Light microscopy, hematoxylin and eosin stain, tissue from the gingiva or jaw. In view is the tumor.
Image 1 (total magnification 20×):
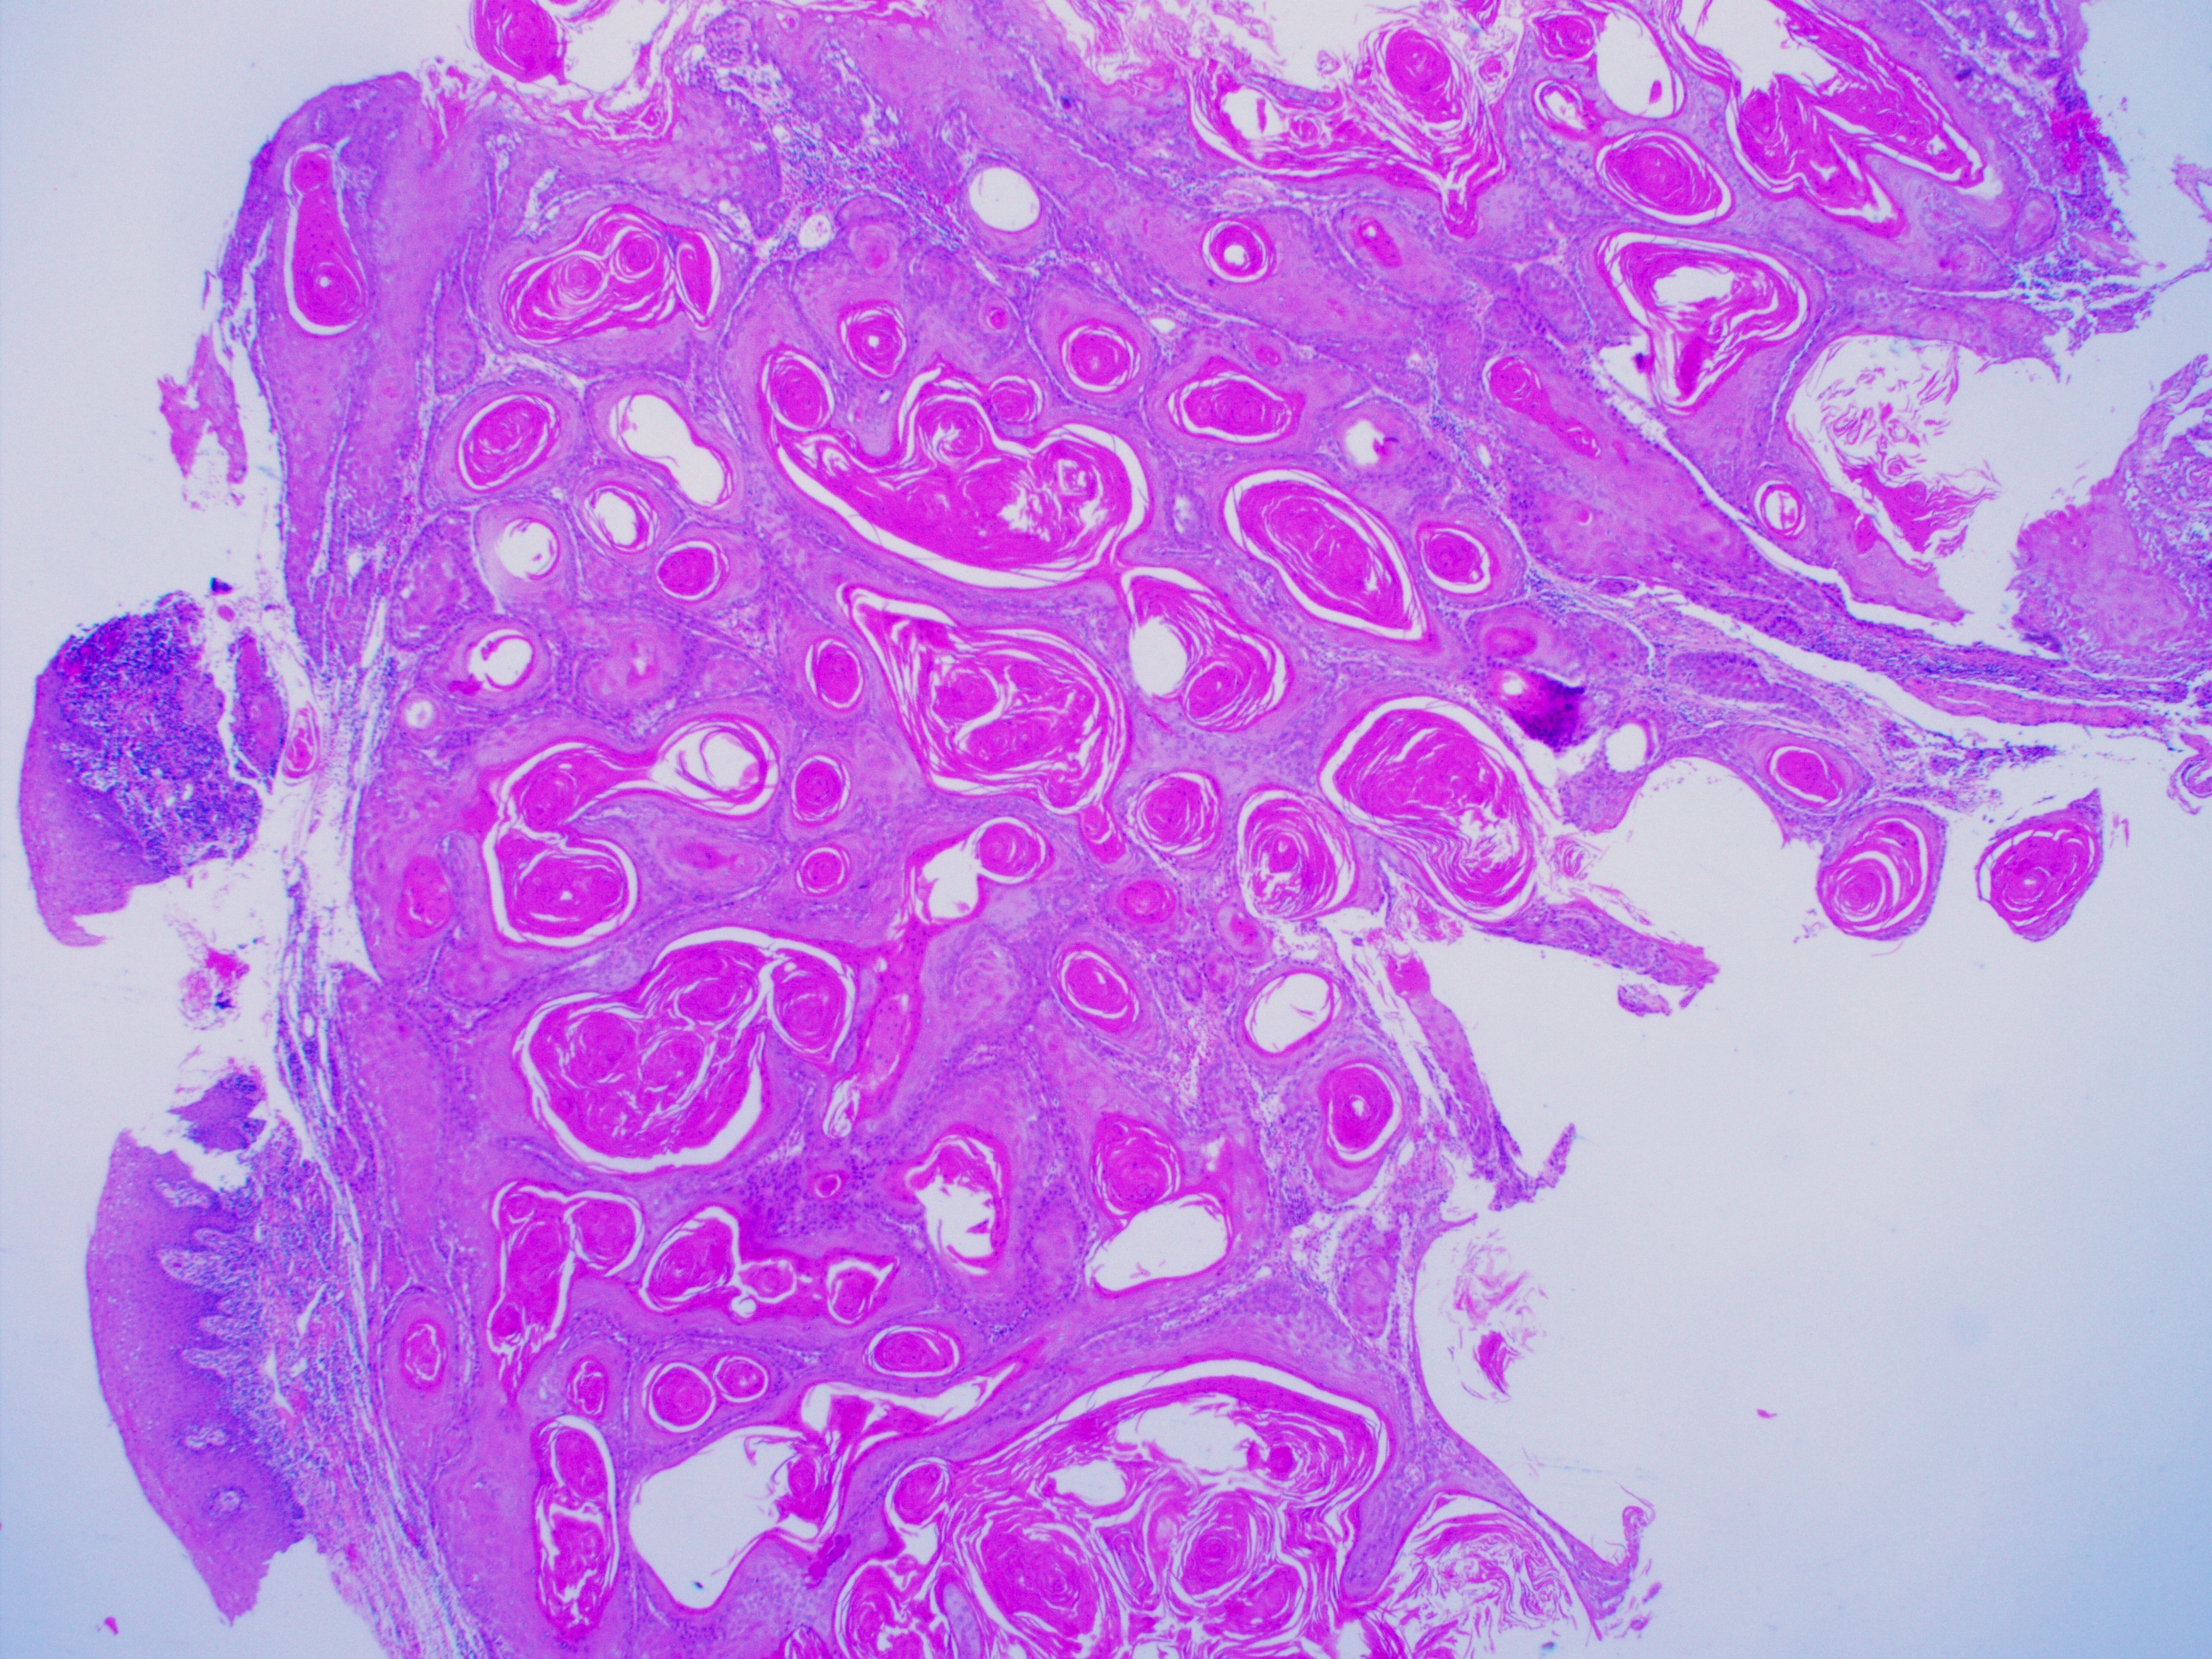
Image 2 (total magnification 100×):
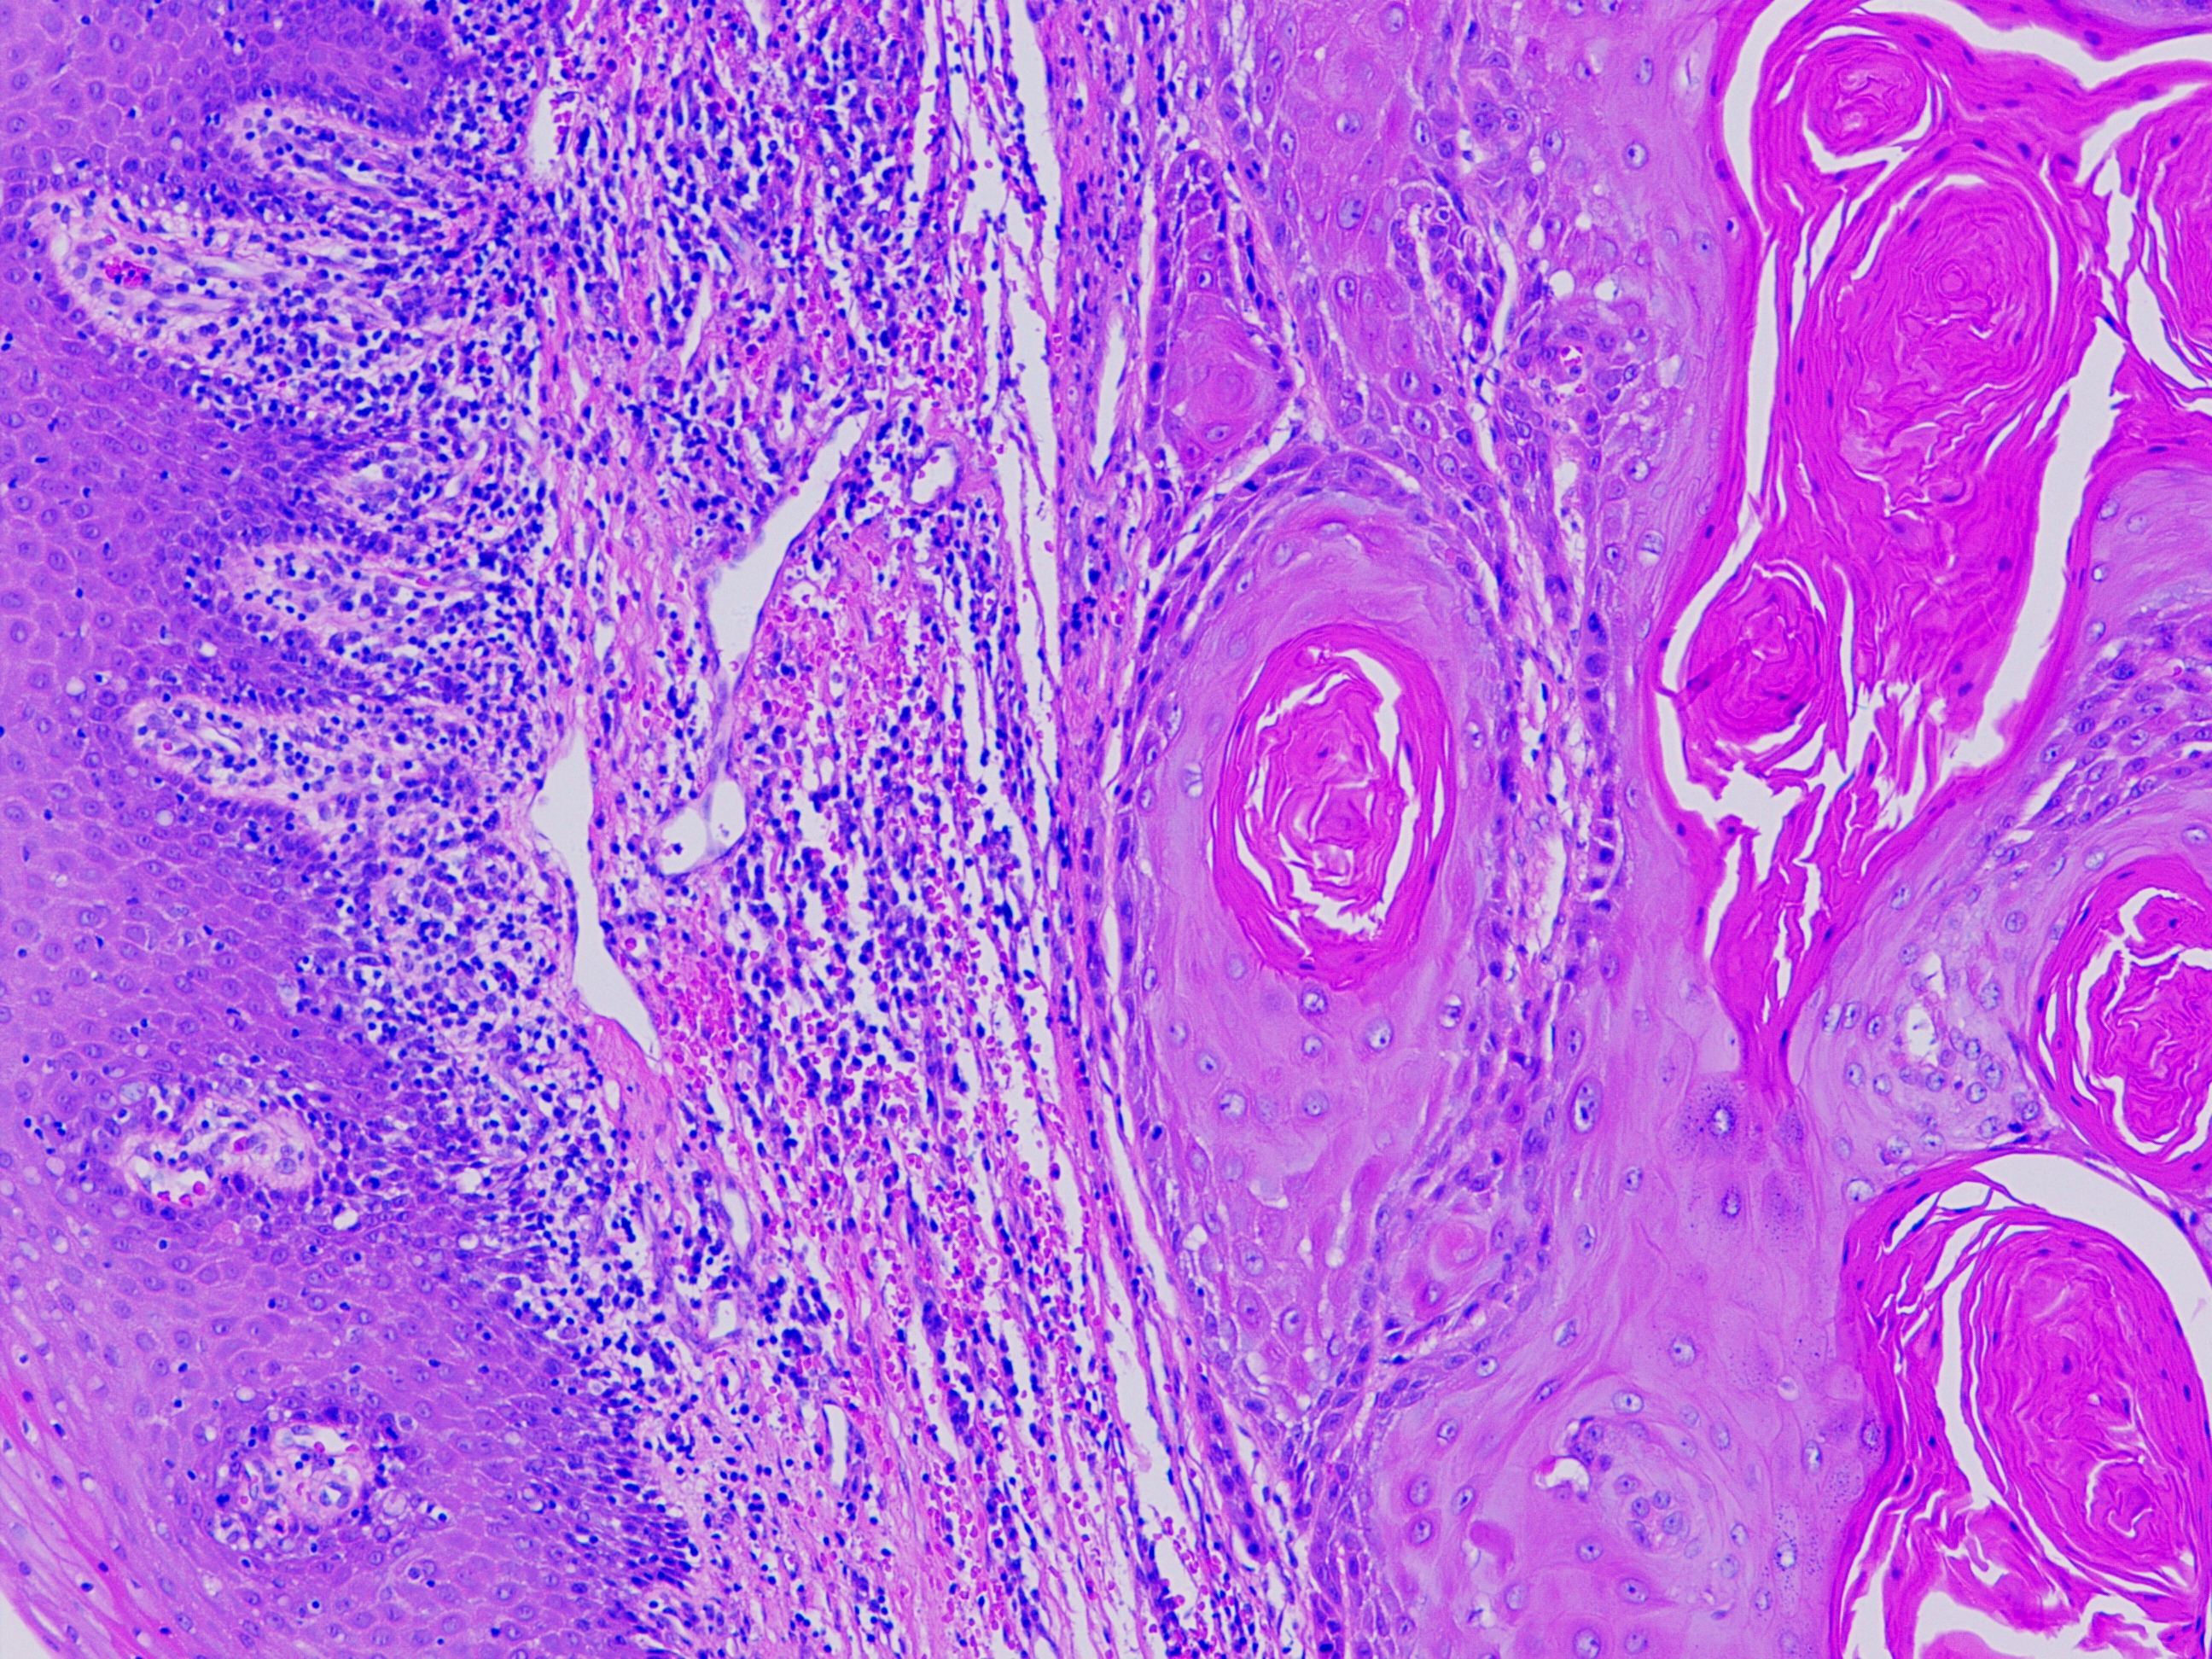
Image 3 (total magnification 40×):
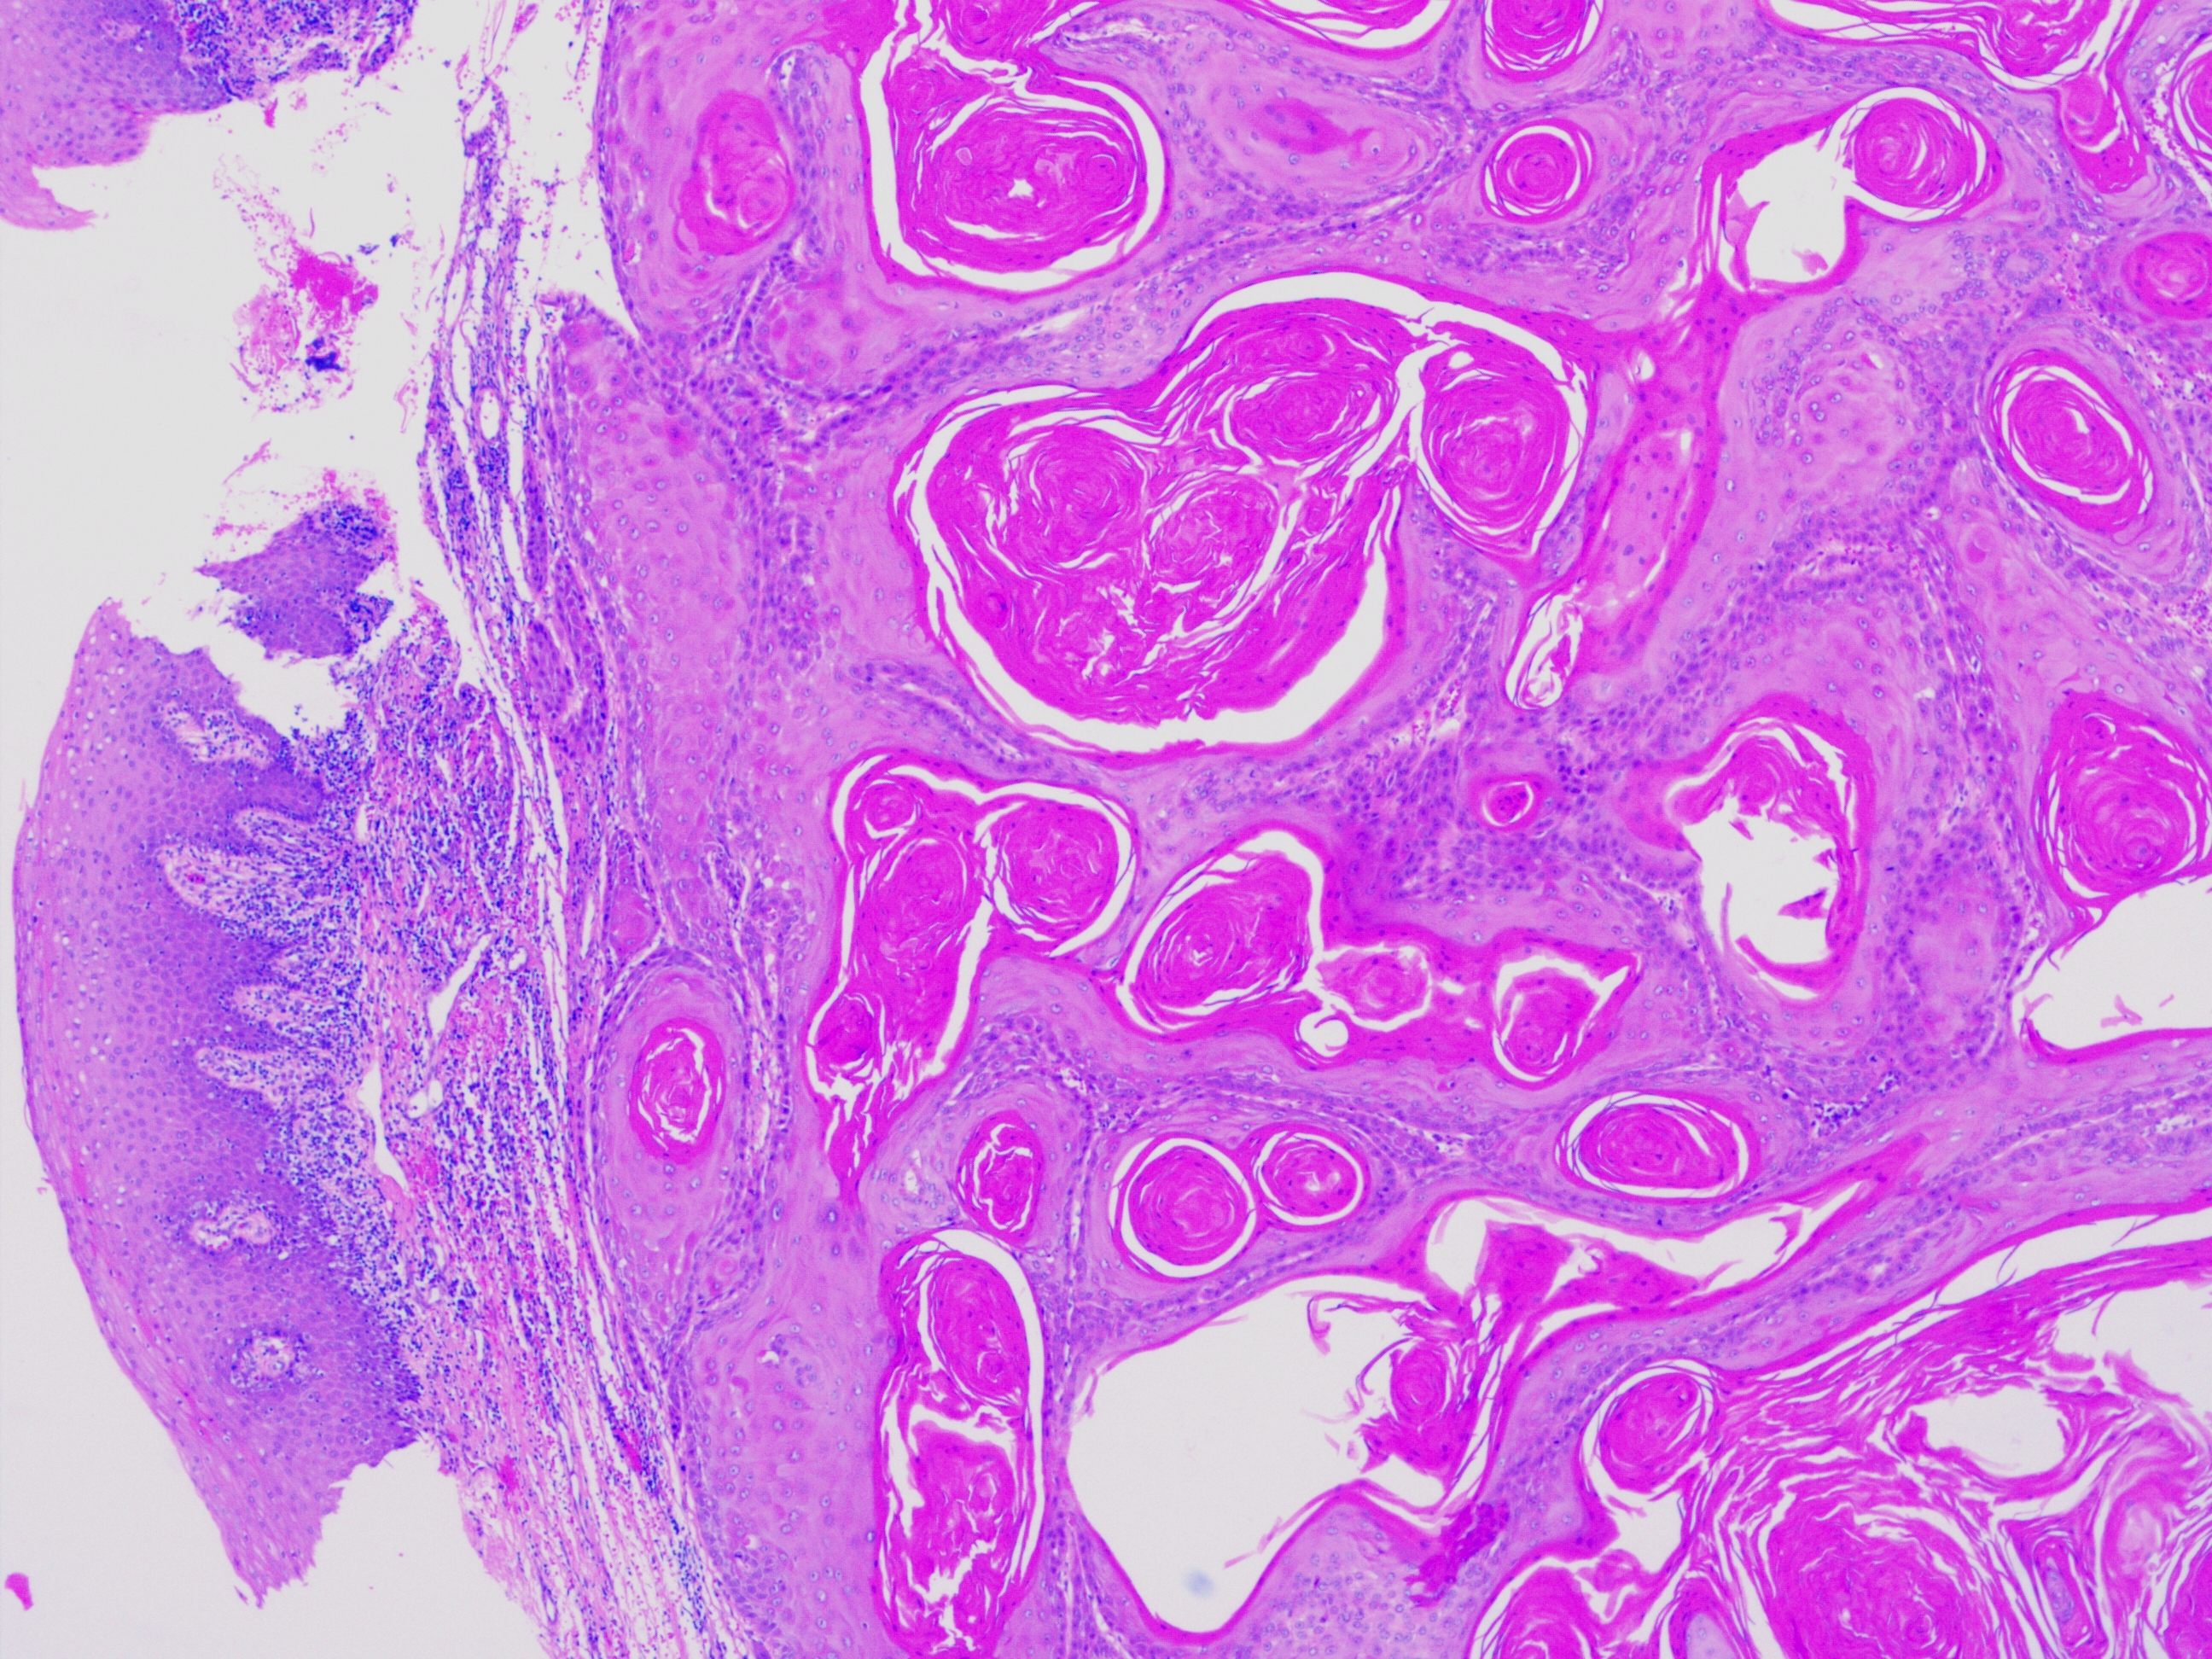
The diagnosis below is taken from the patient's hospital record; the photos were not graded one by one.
The recorded diagnosis is well differentiated oral squamous cell carcinoma.